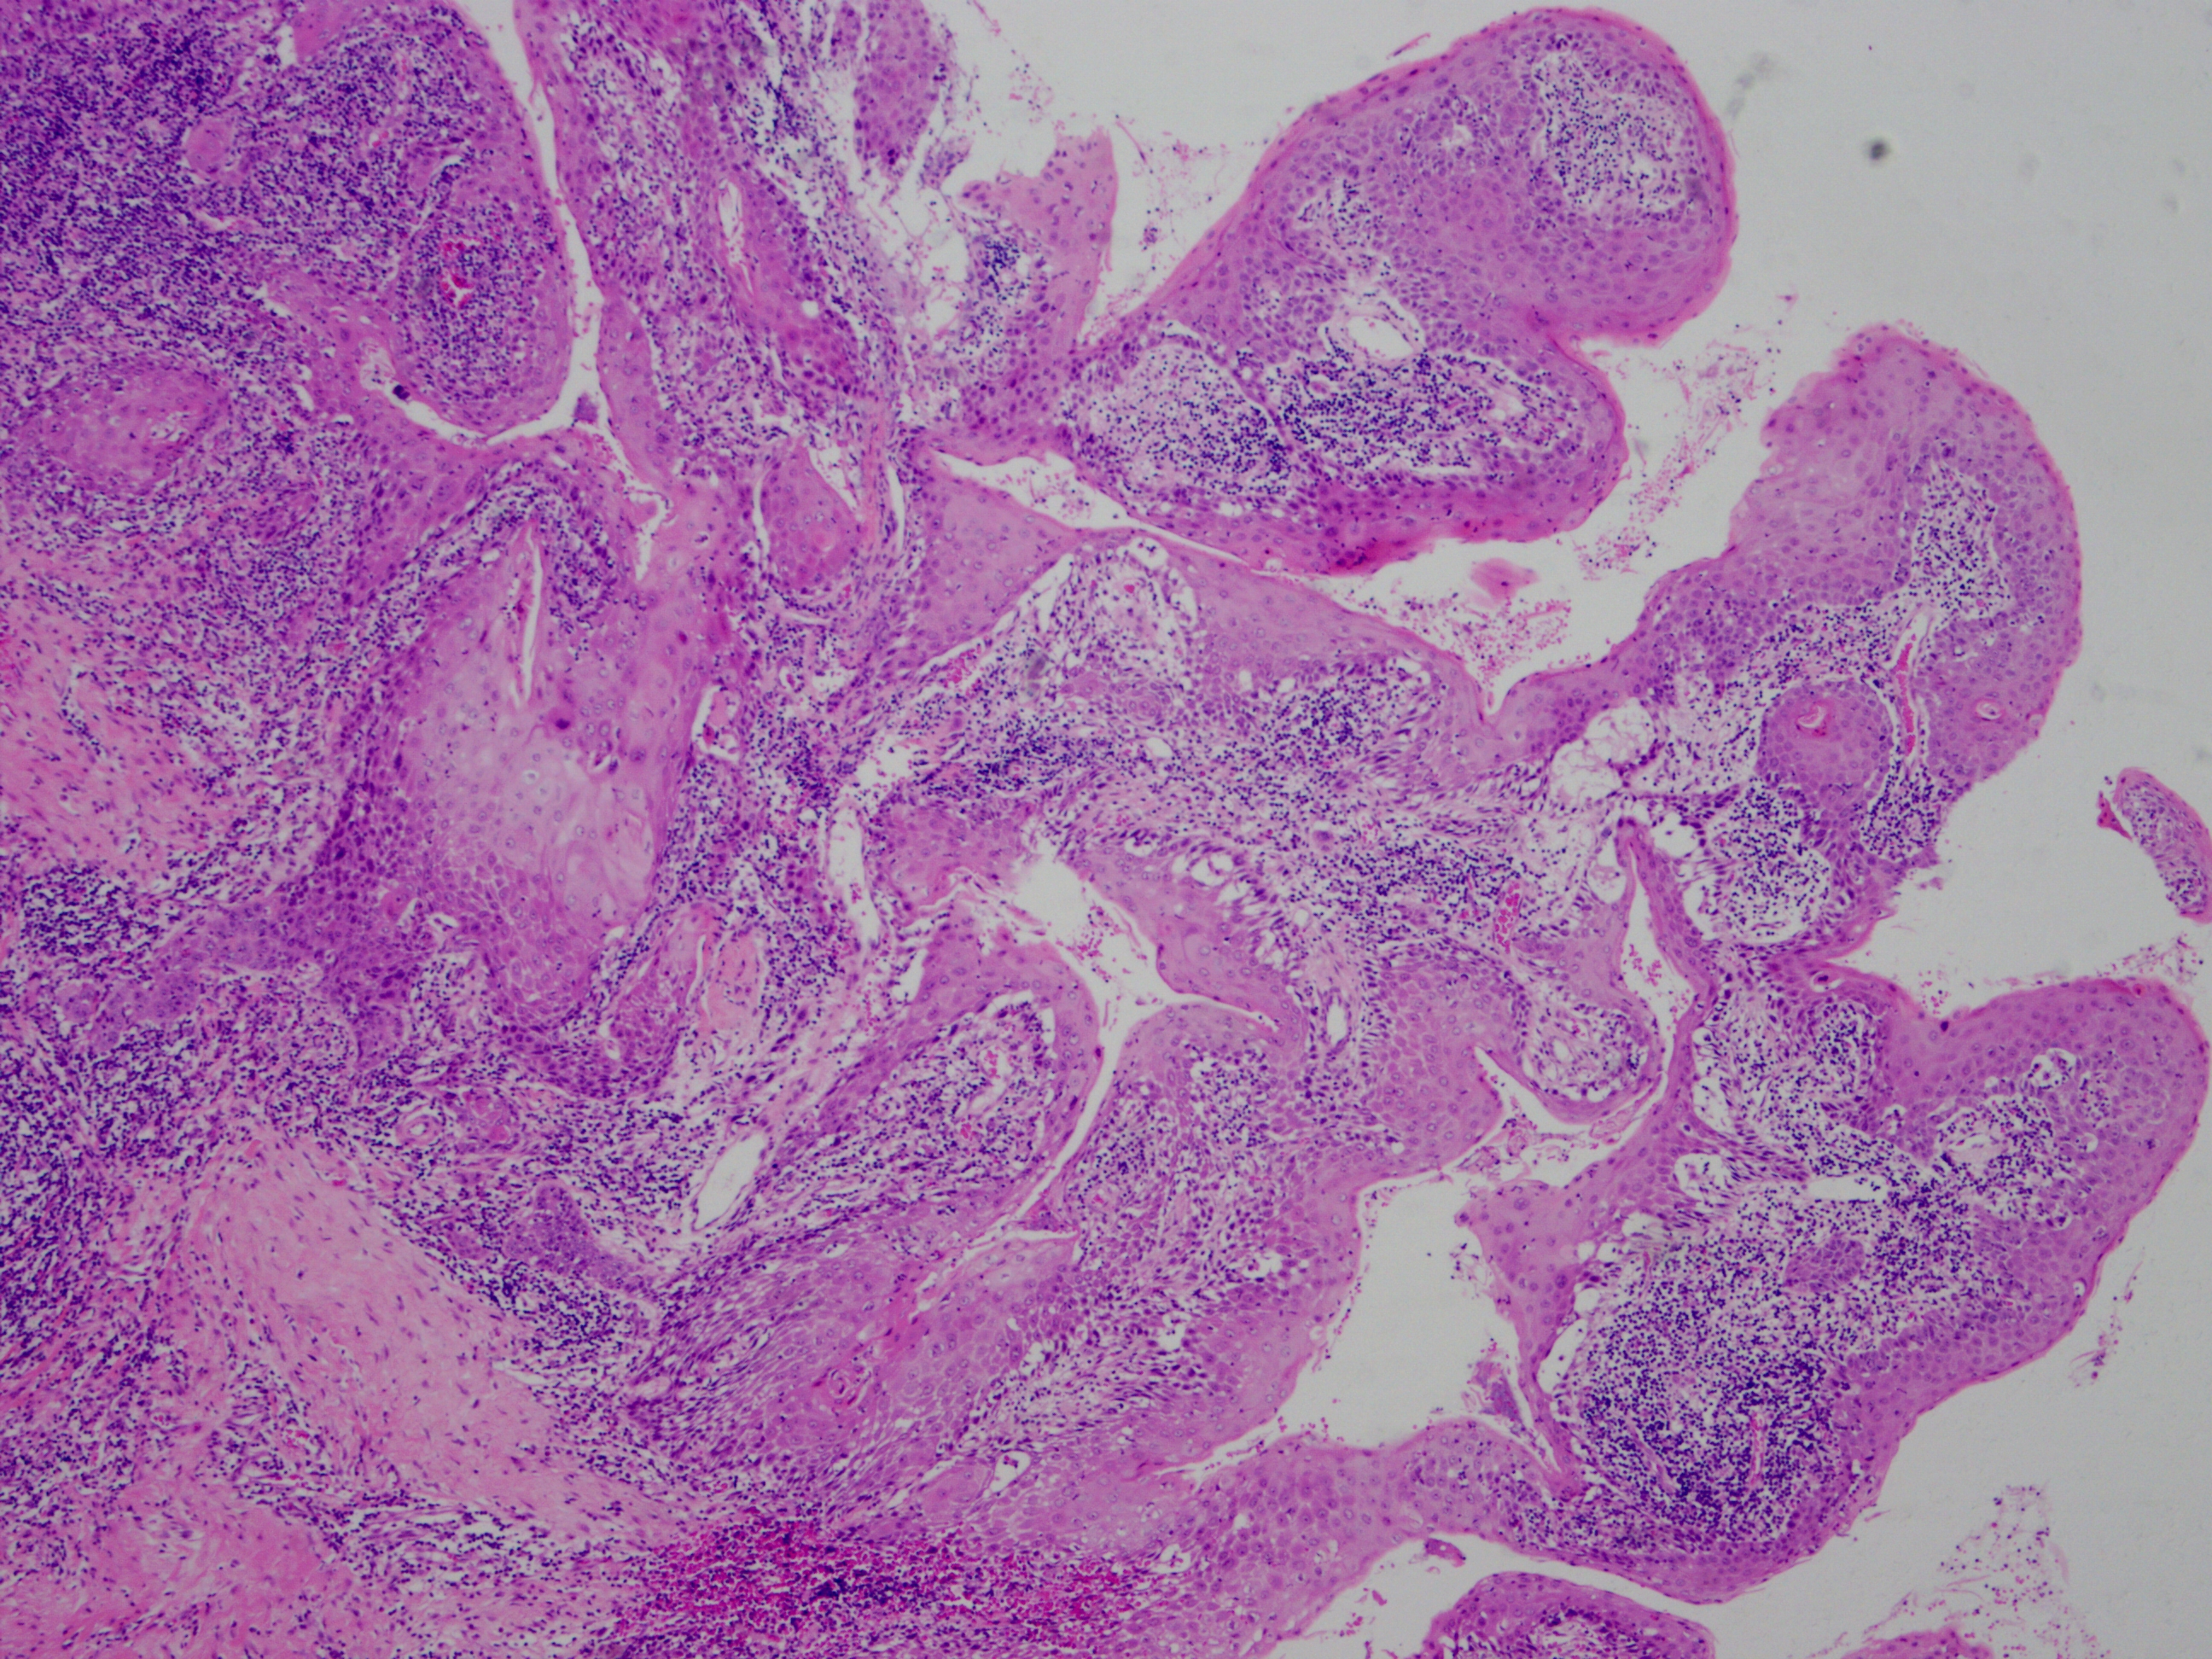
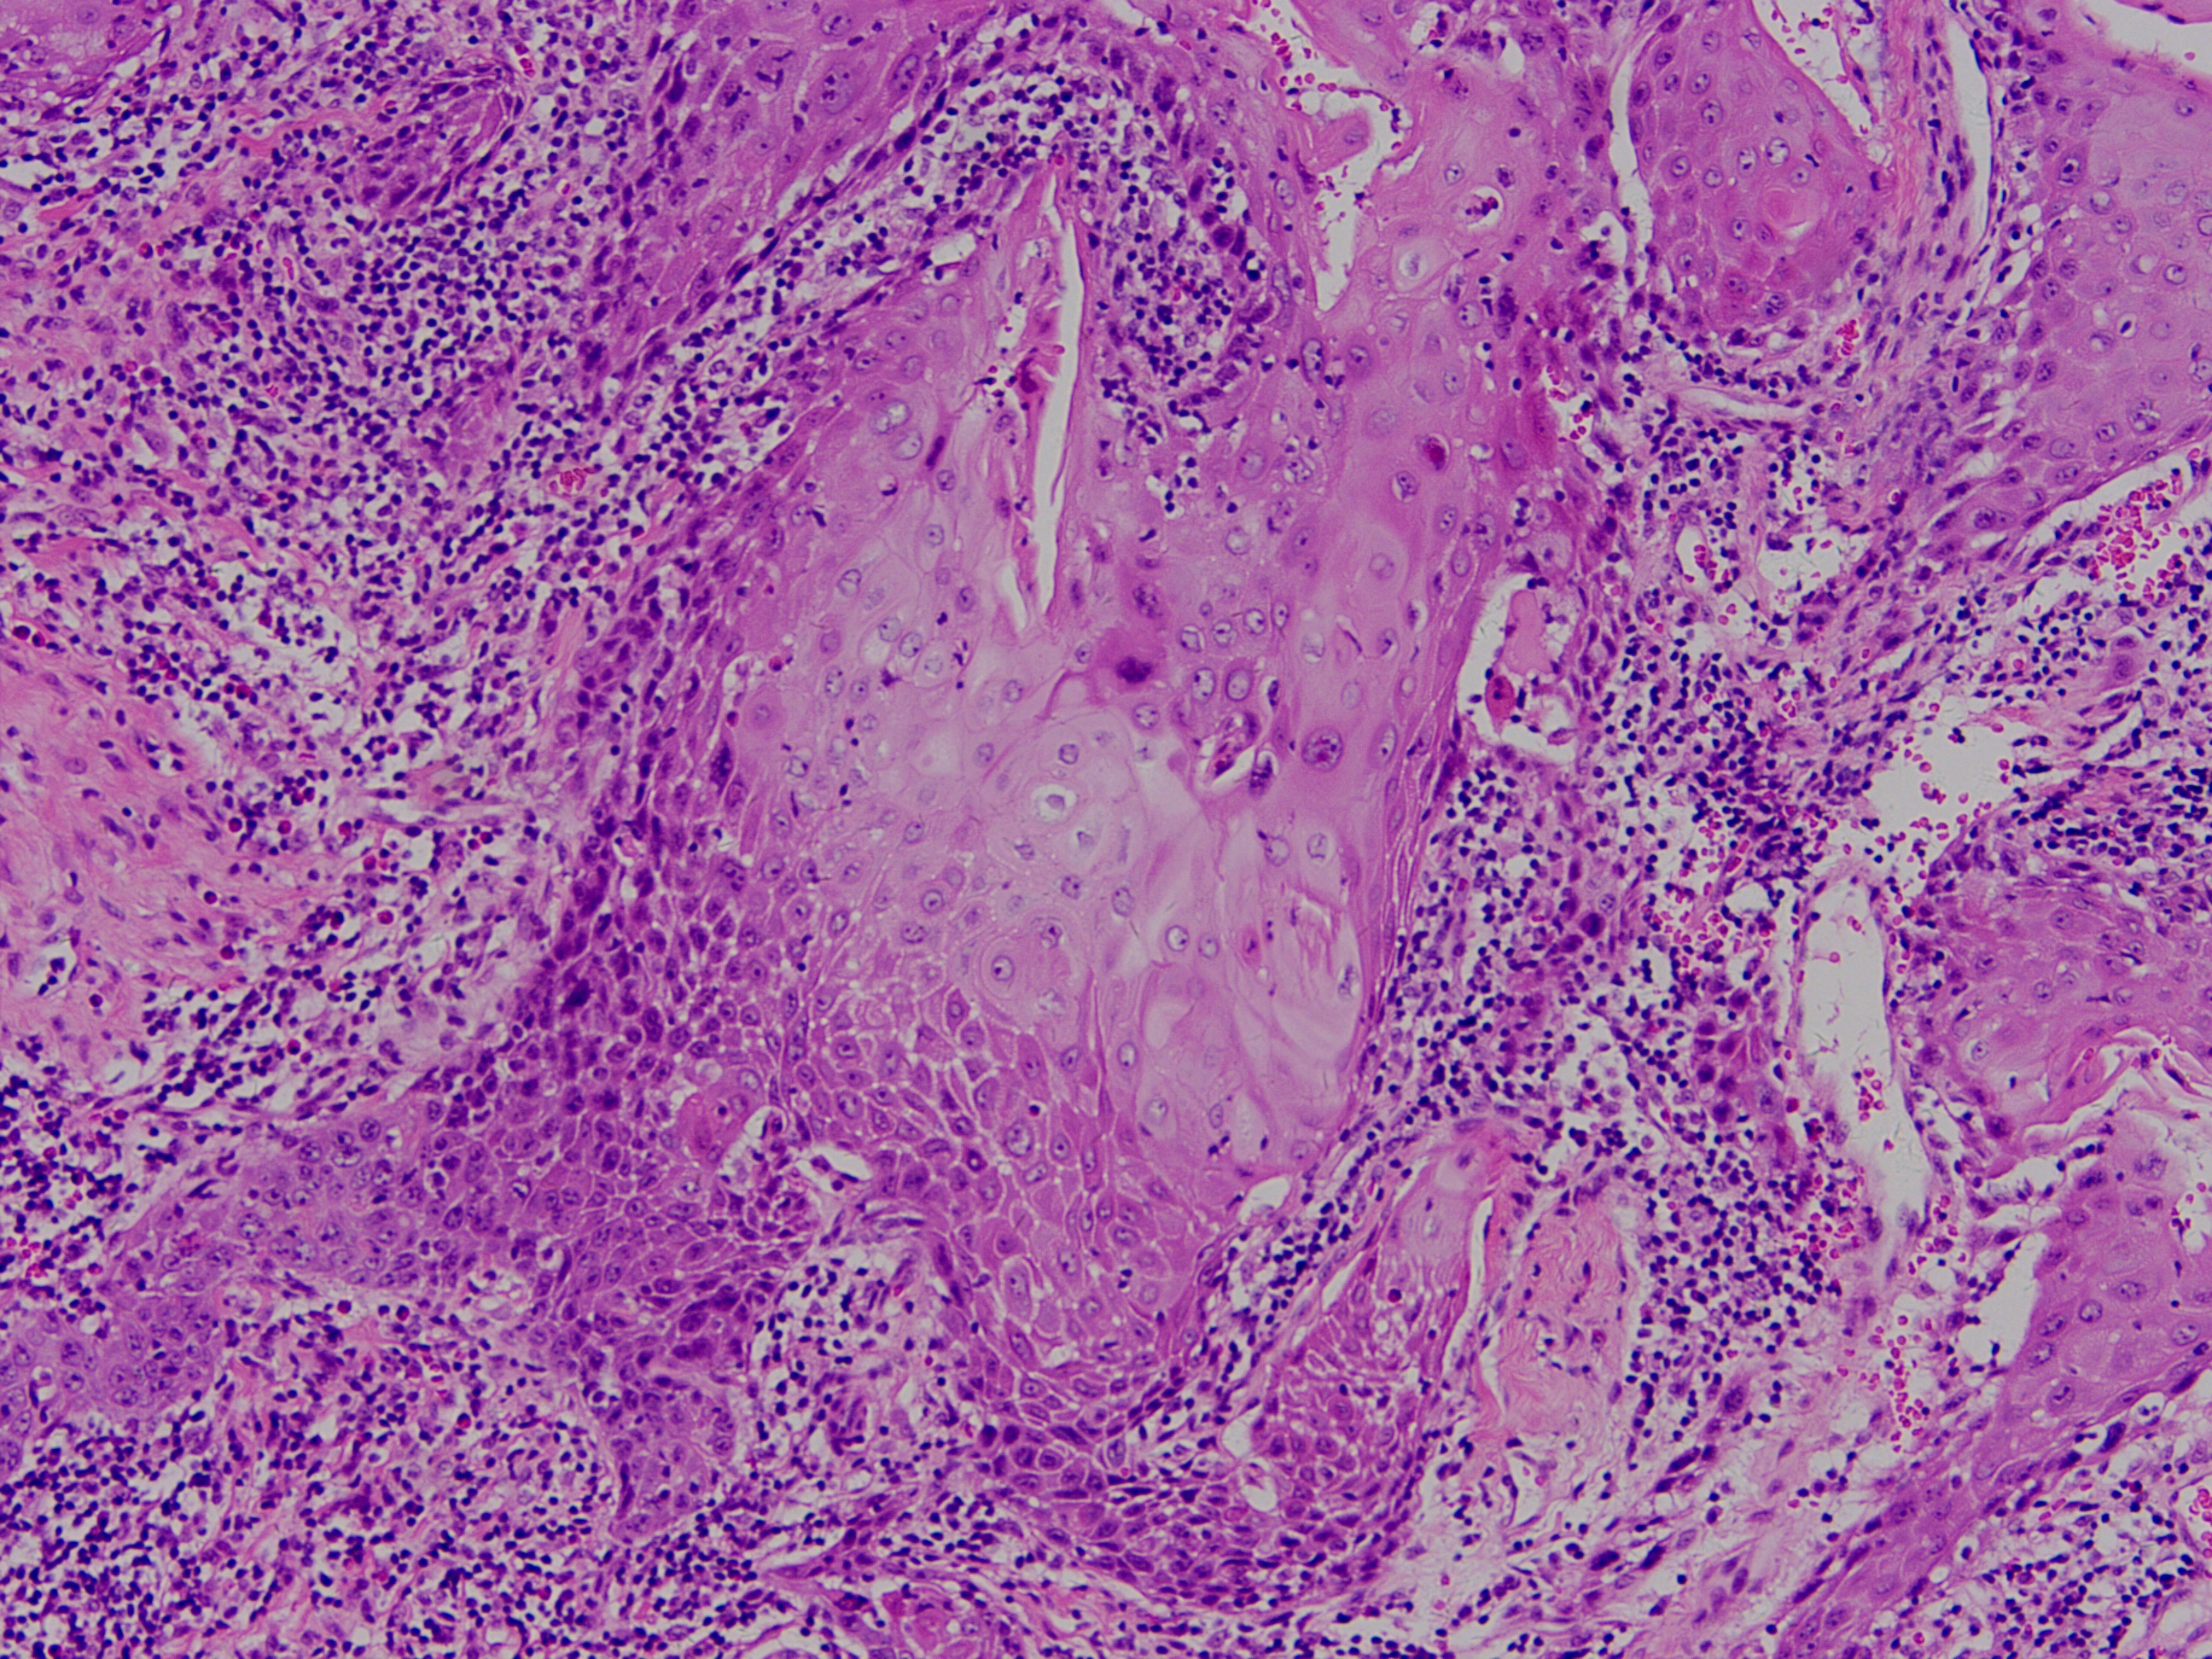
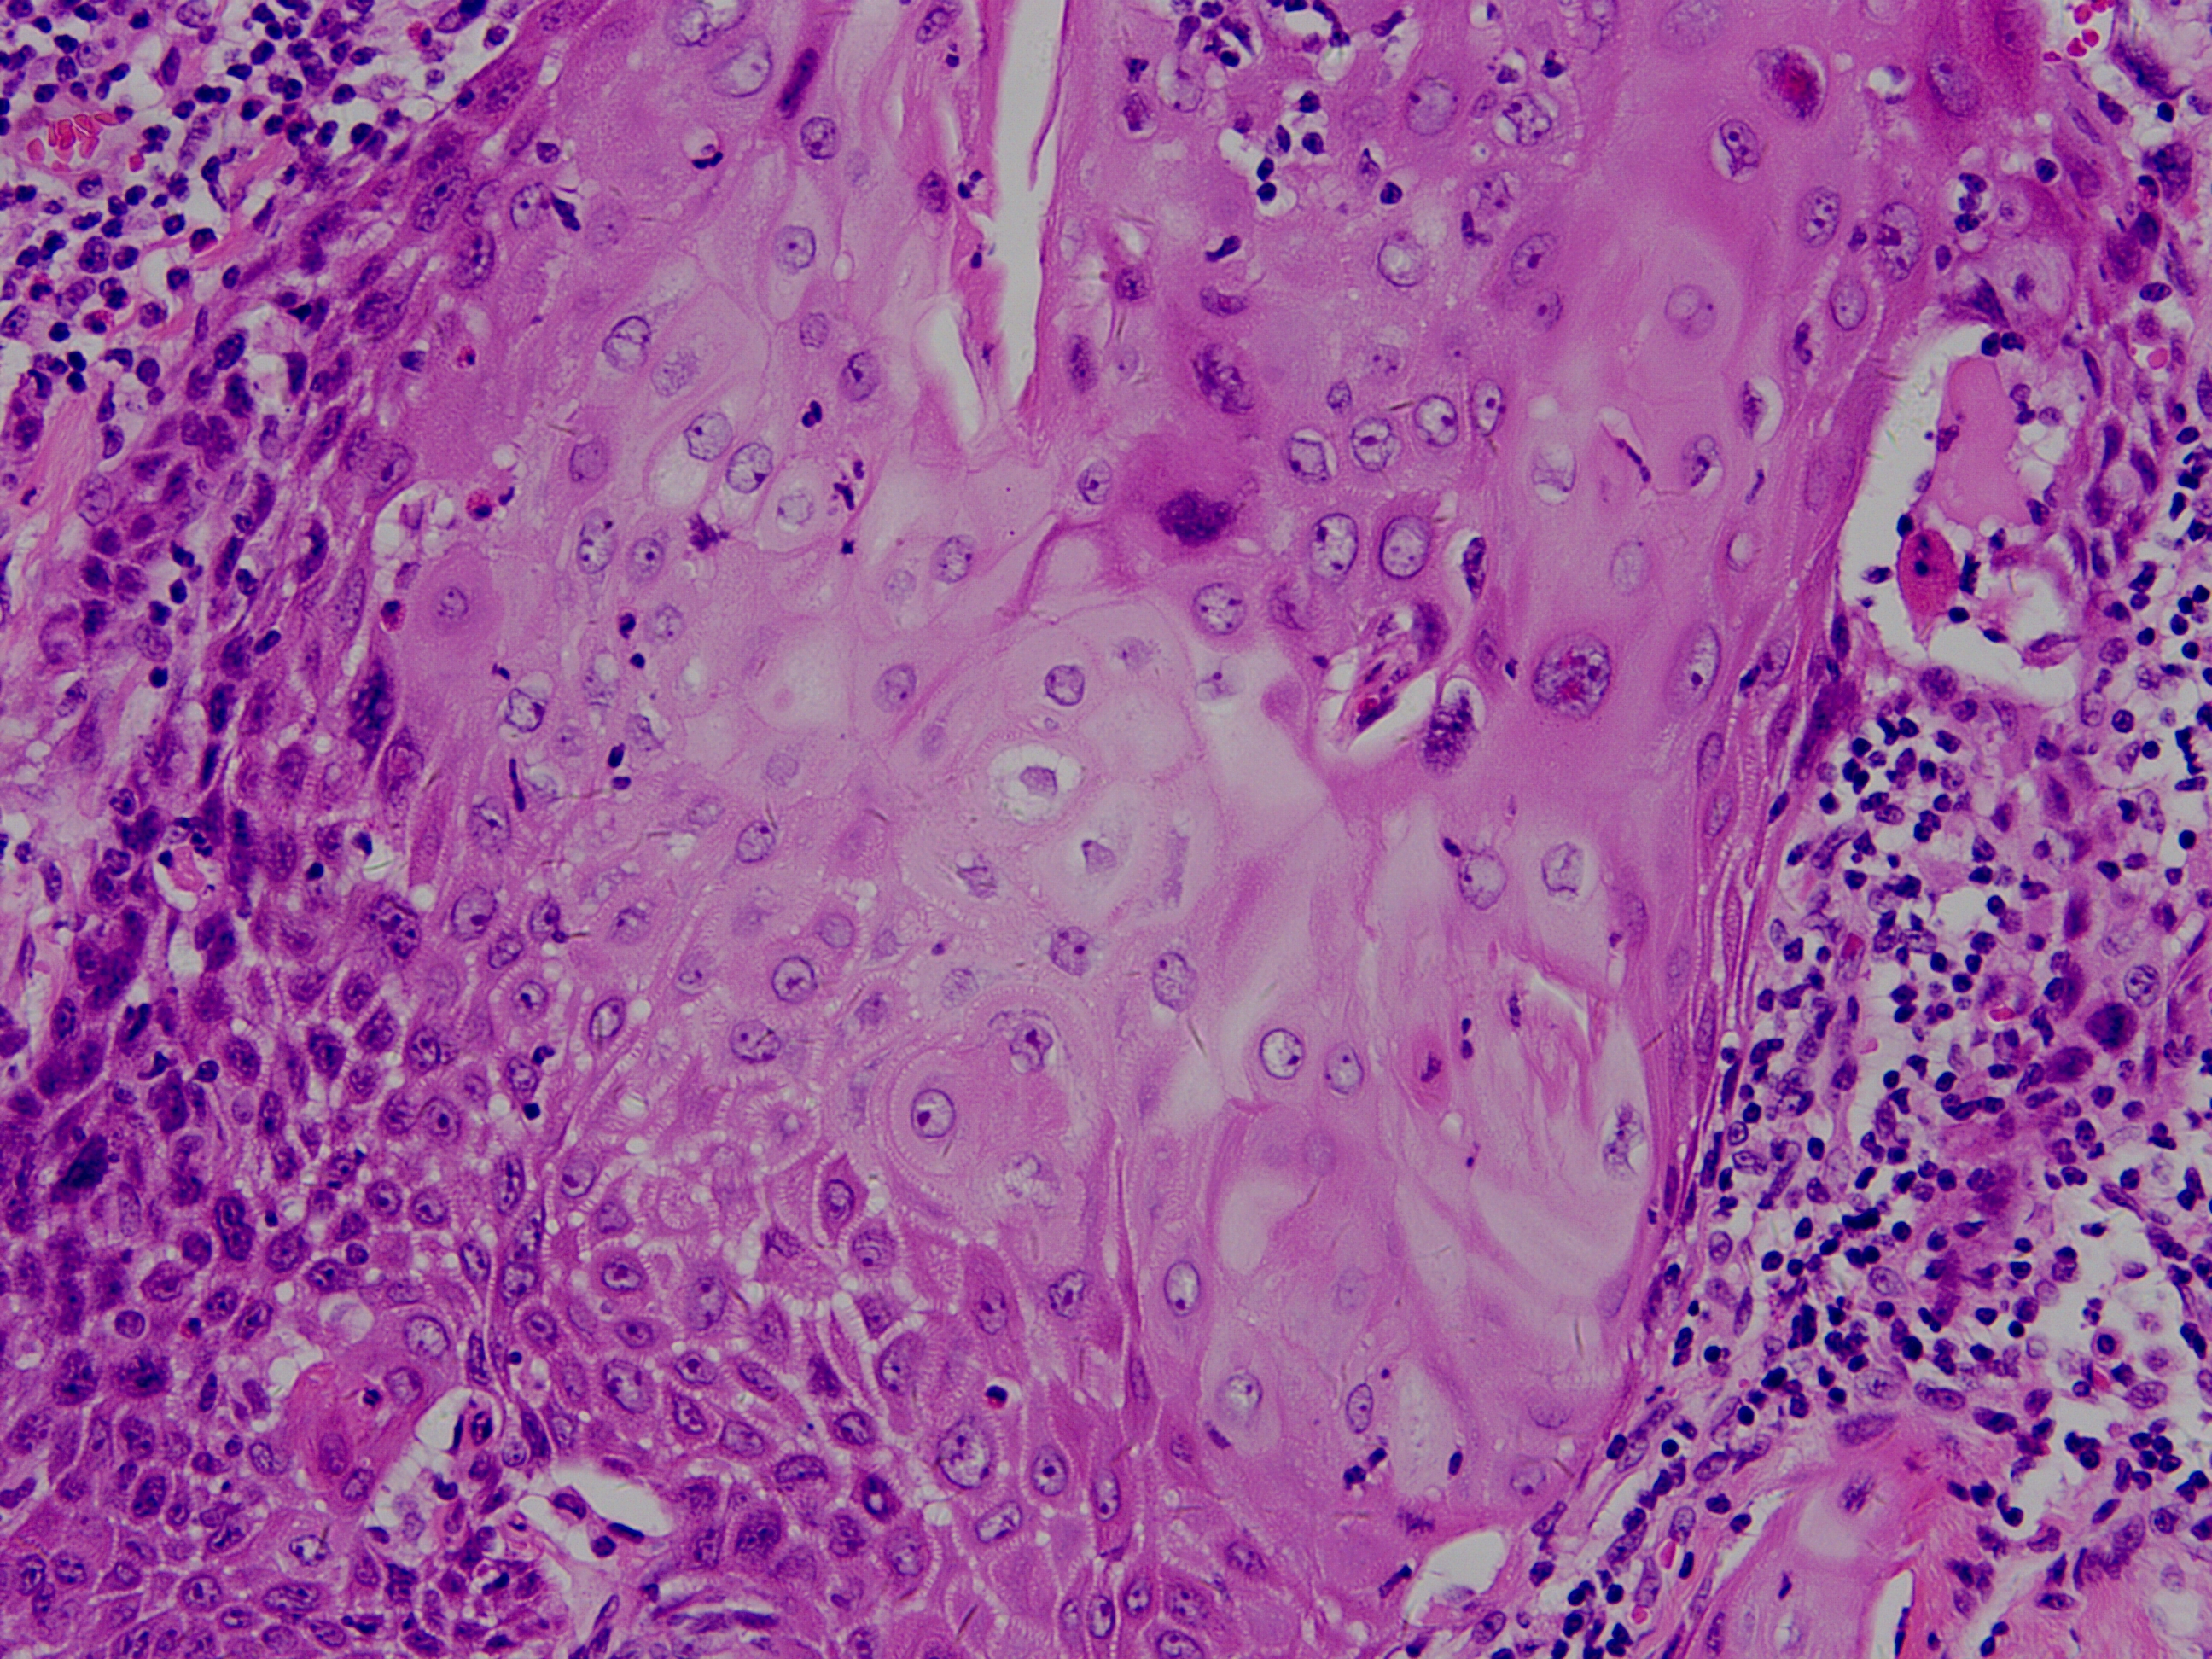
Paraffin section from the inner cheek, H&E: three views of one area from the central part of the tumor with objectives of 4×, 10× and 20×, in that order.
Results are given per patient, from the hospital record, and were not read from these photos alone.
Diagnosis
Squamous cell carcinoma (SCC), well differentiated.
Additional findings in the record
The record also documents metastasis to head and neck lymph nodes. No evidence of vascular invasion or perineural invasion (PNI) is recorded. The surgical margin was negative.